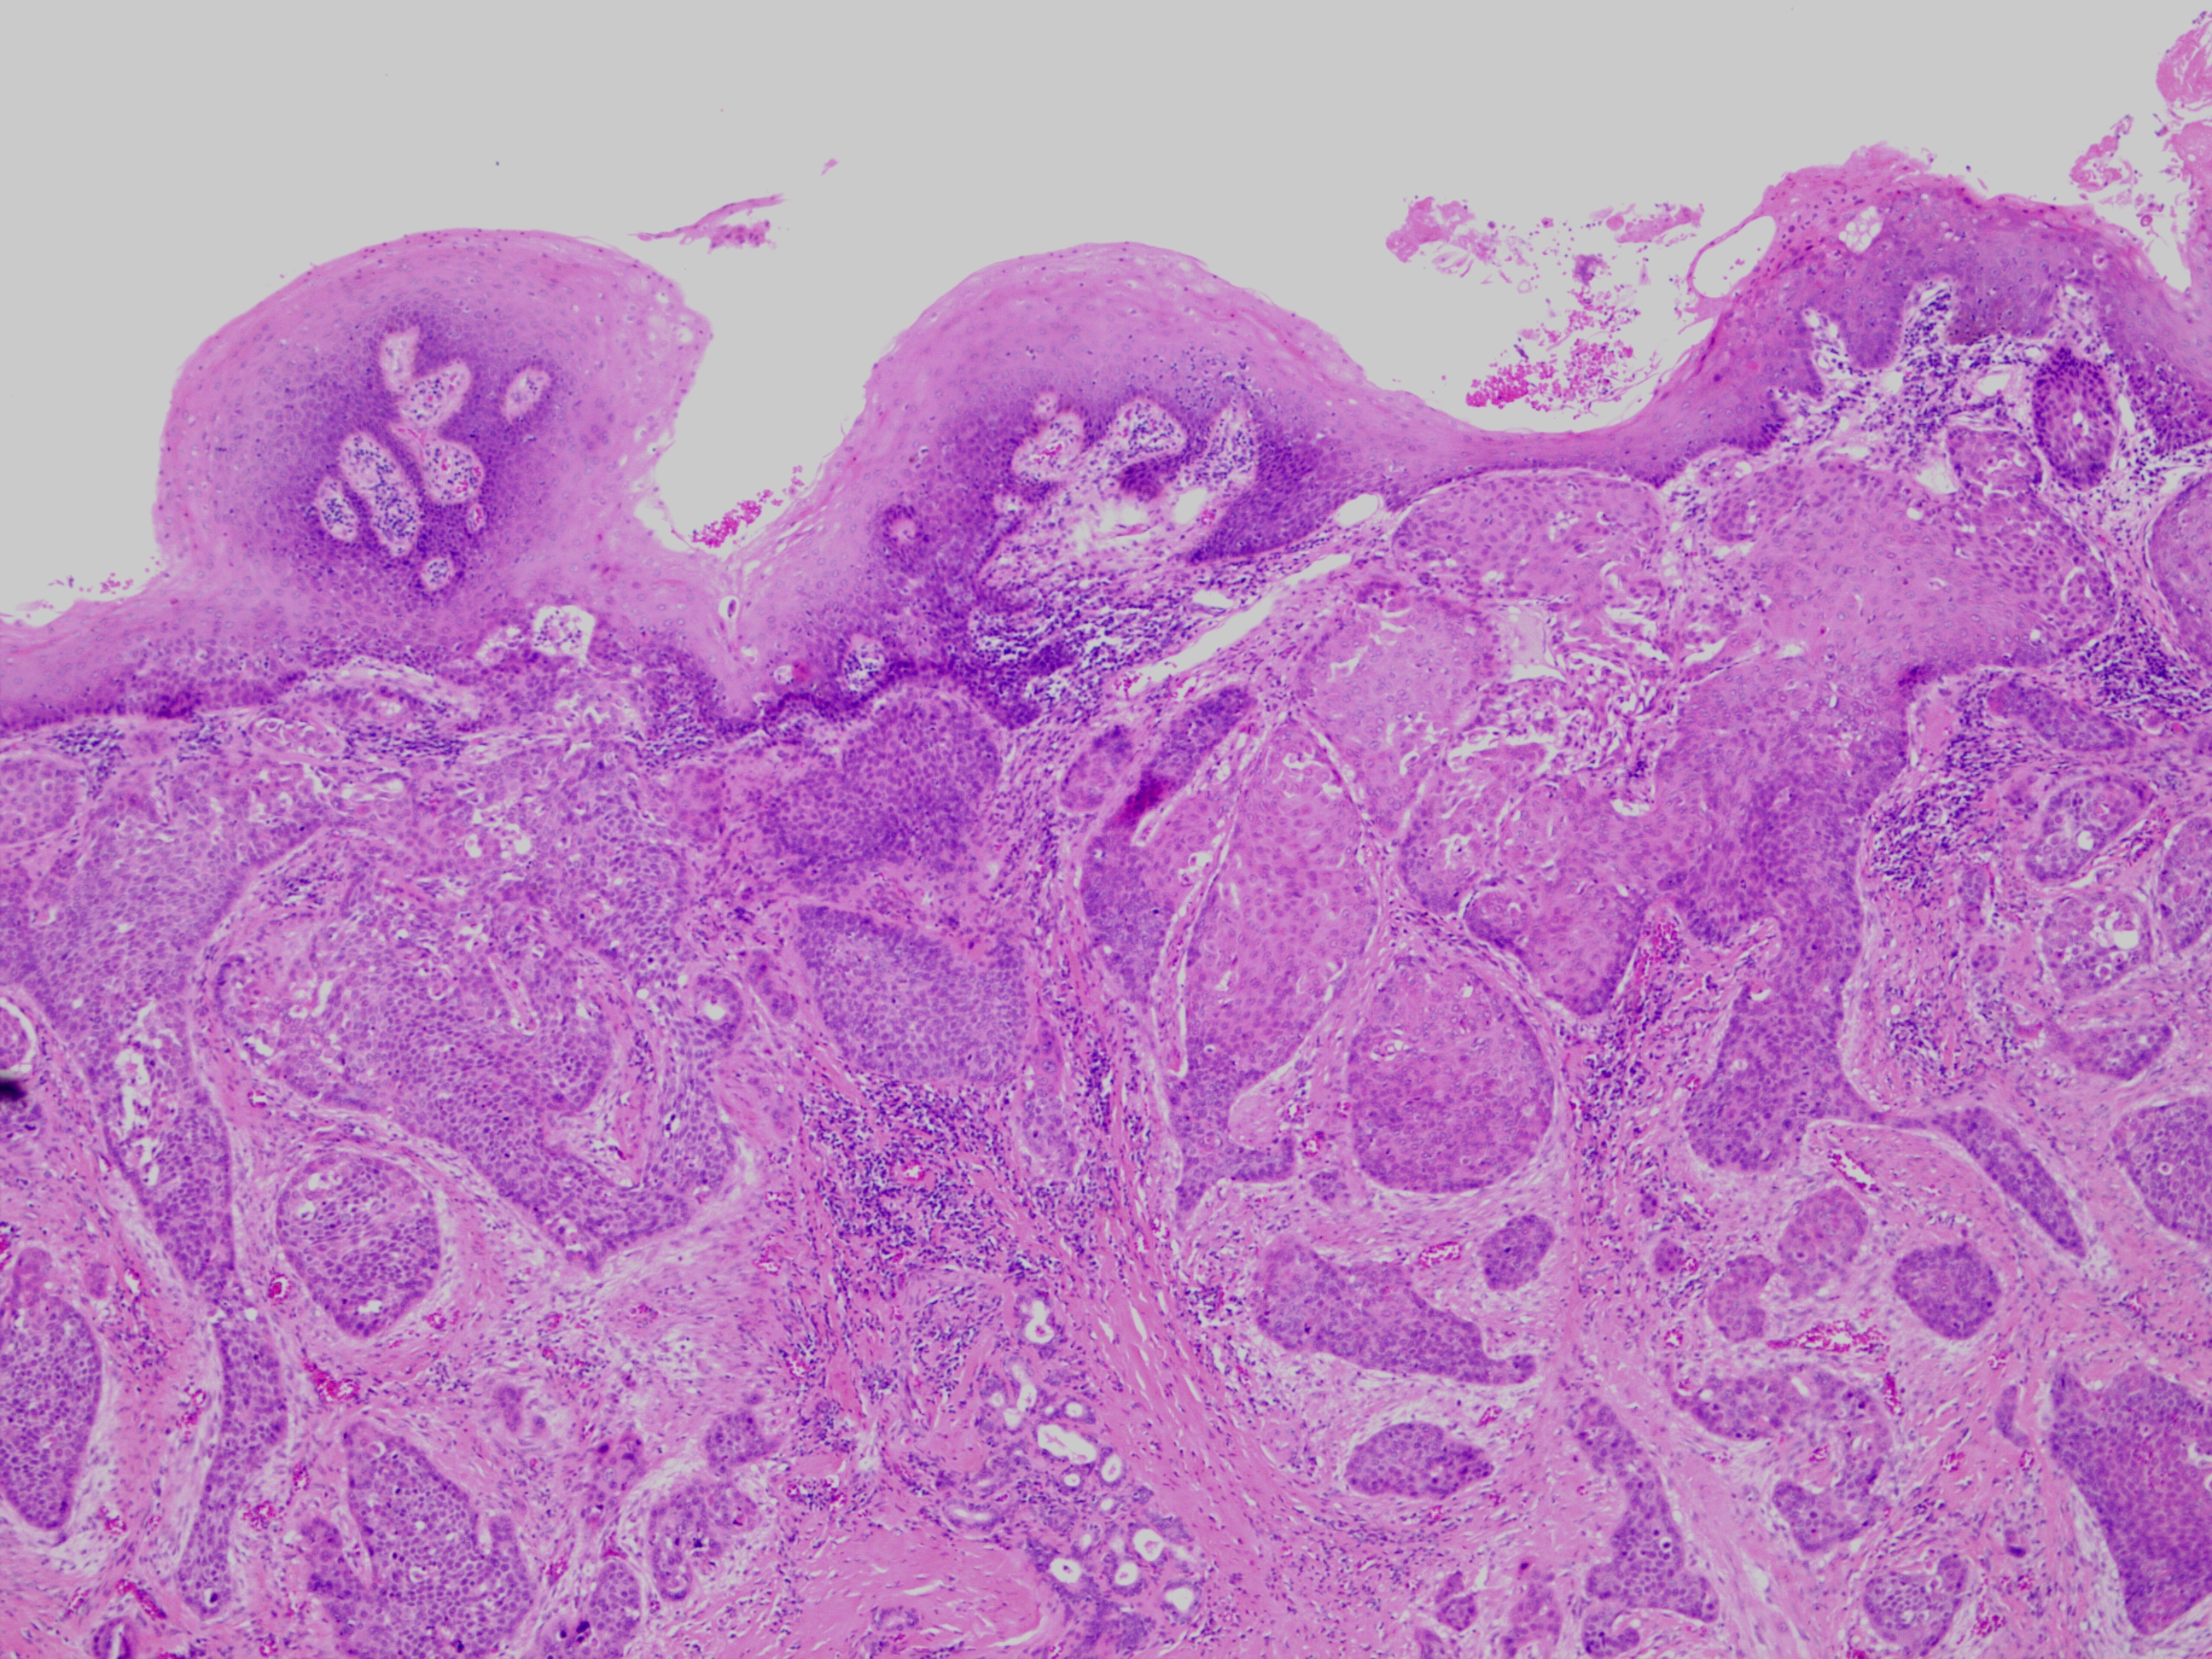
Above: 4x objective.
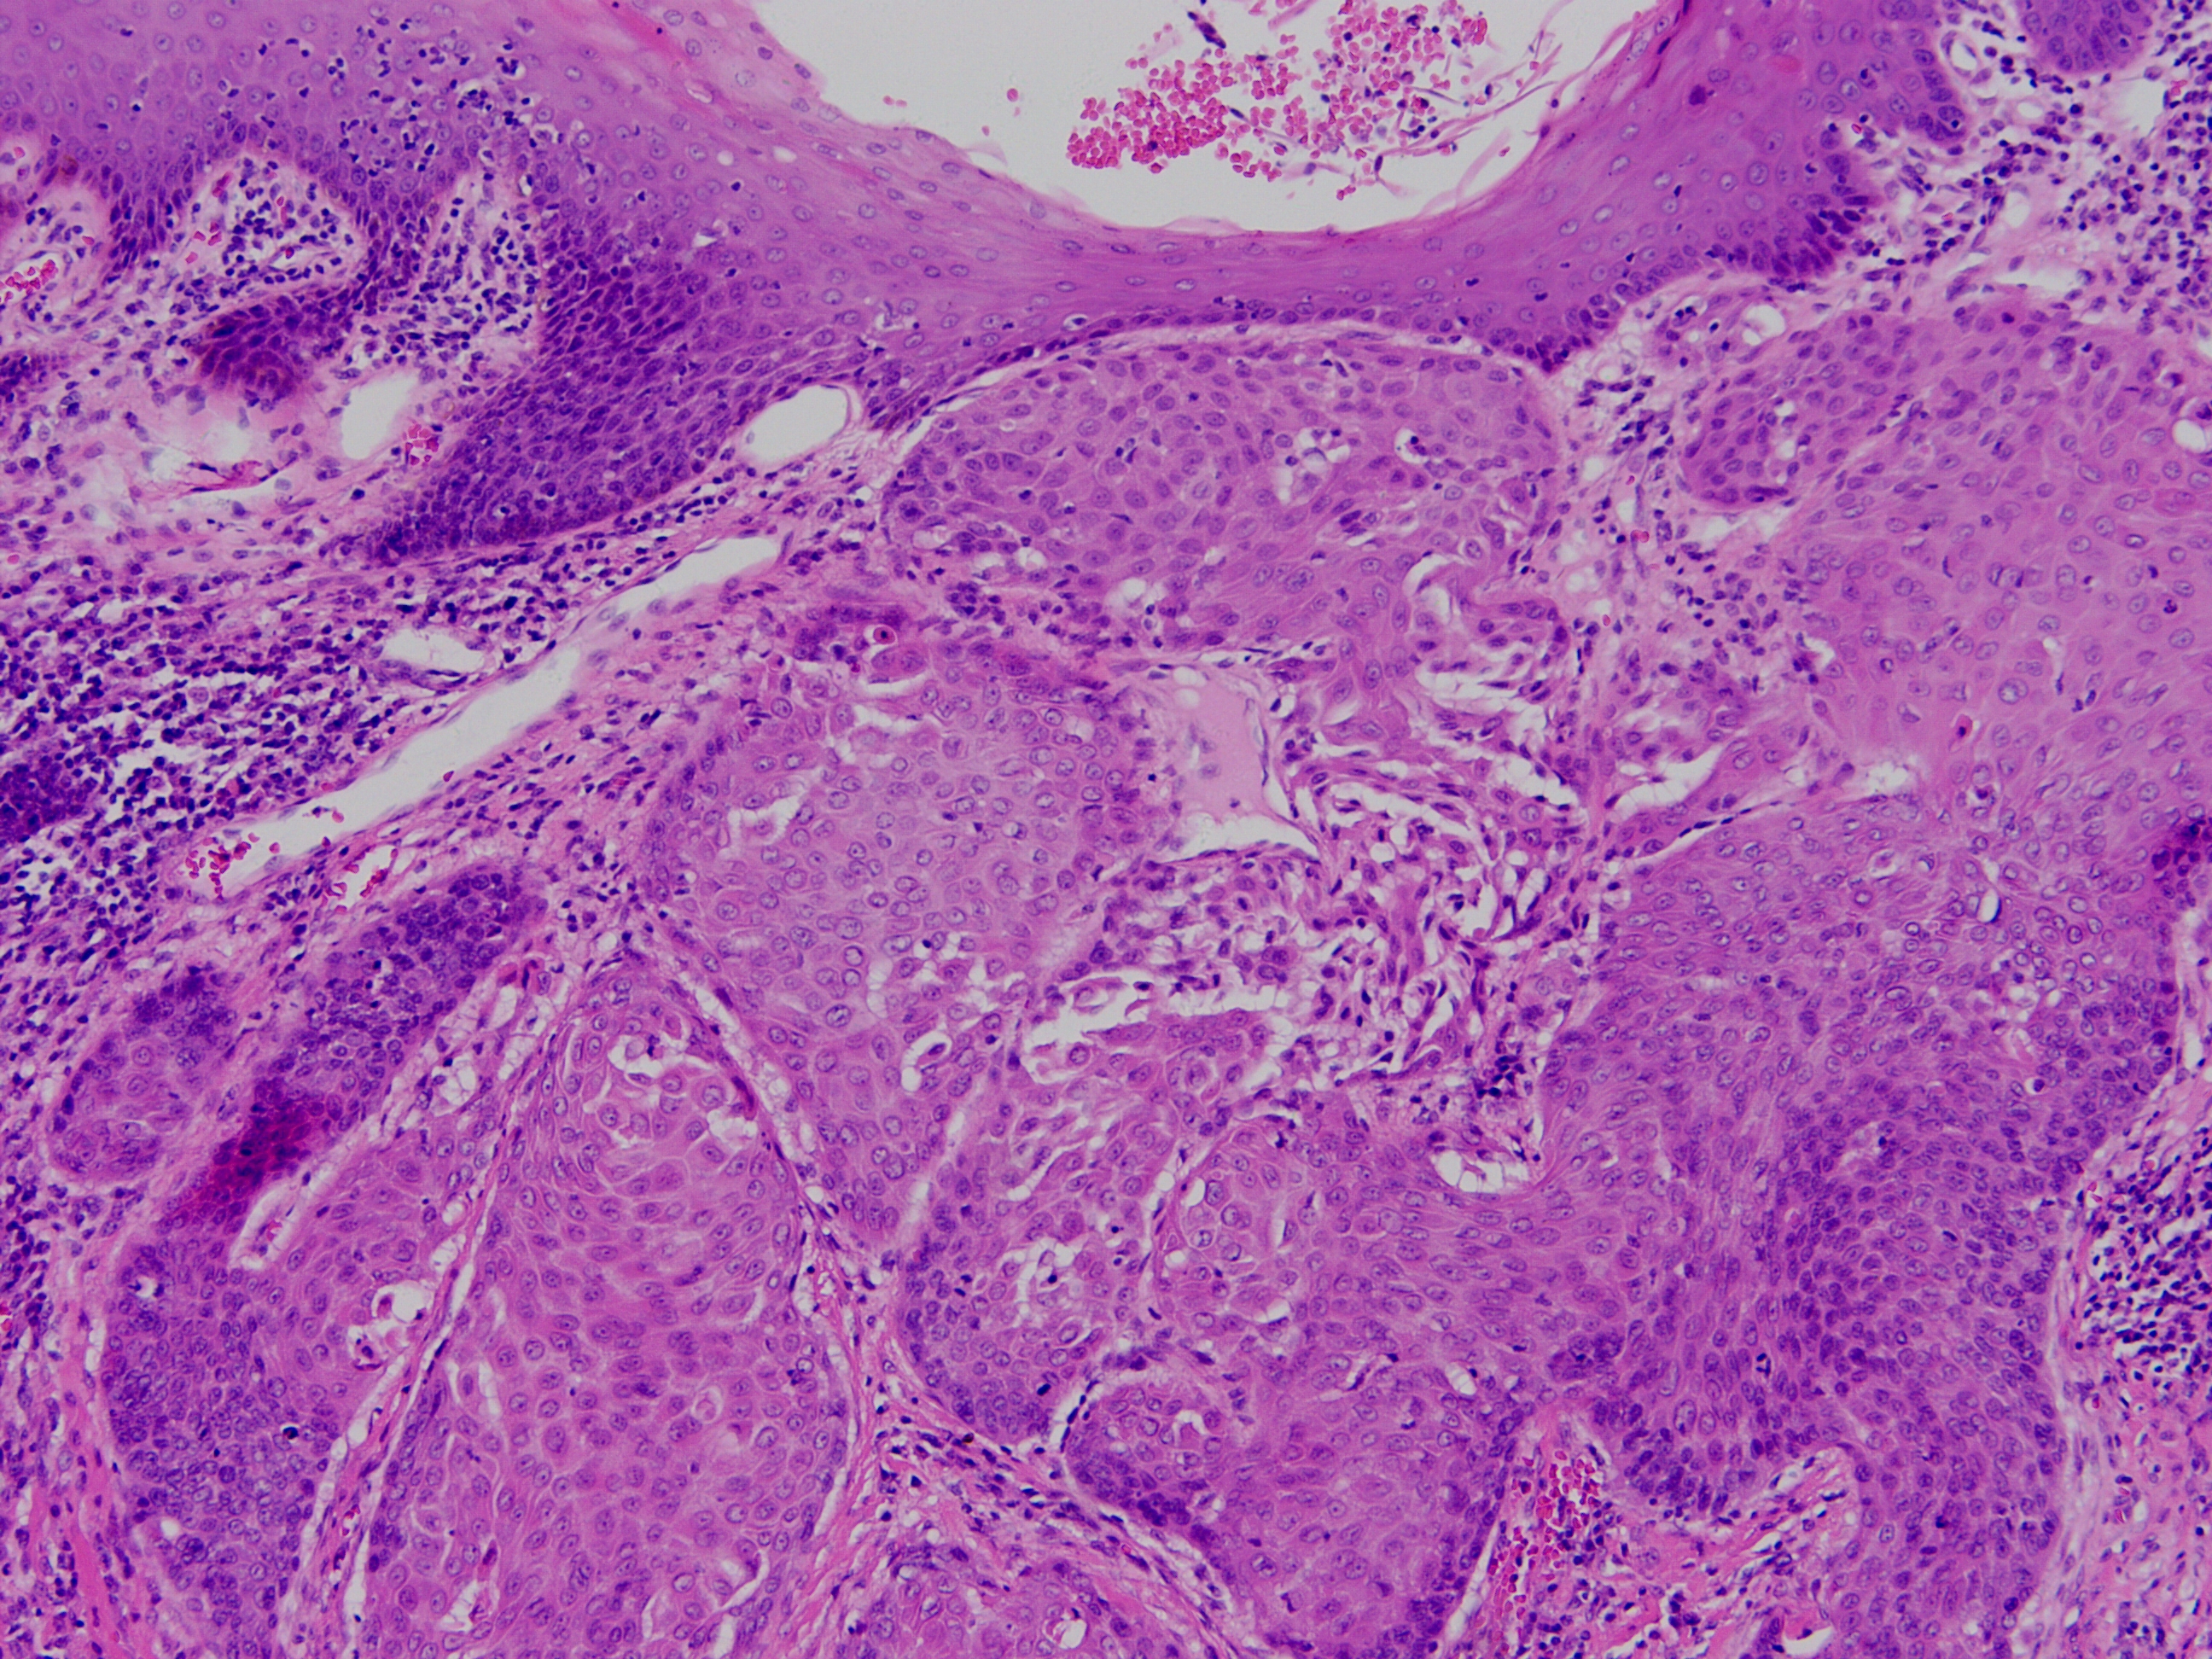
Above: 10x objective.
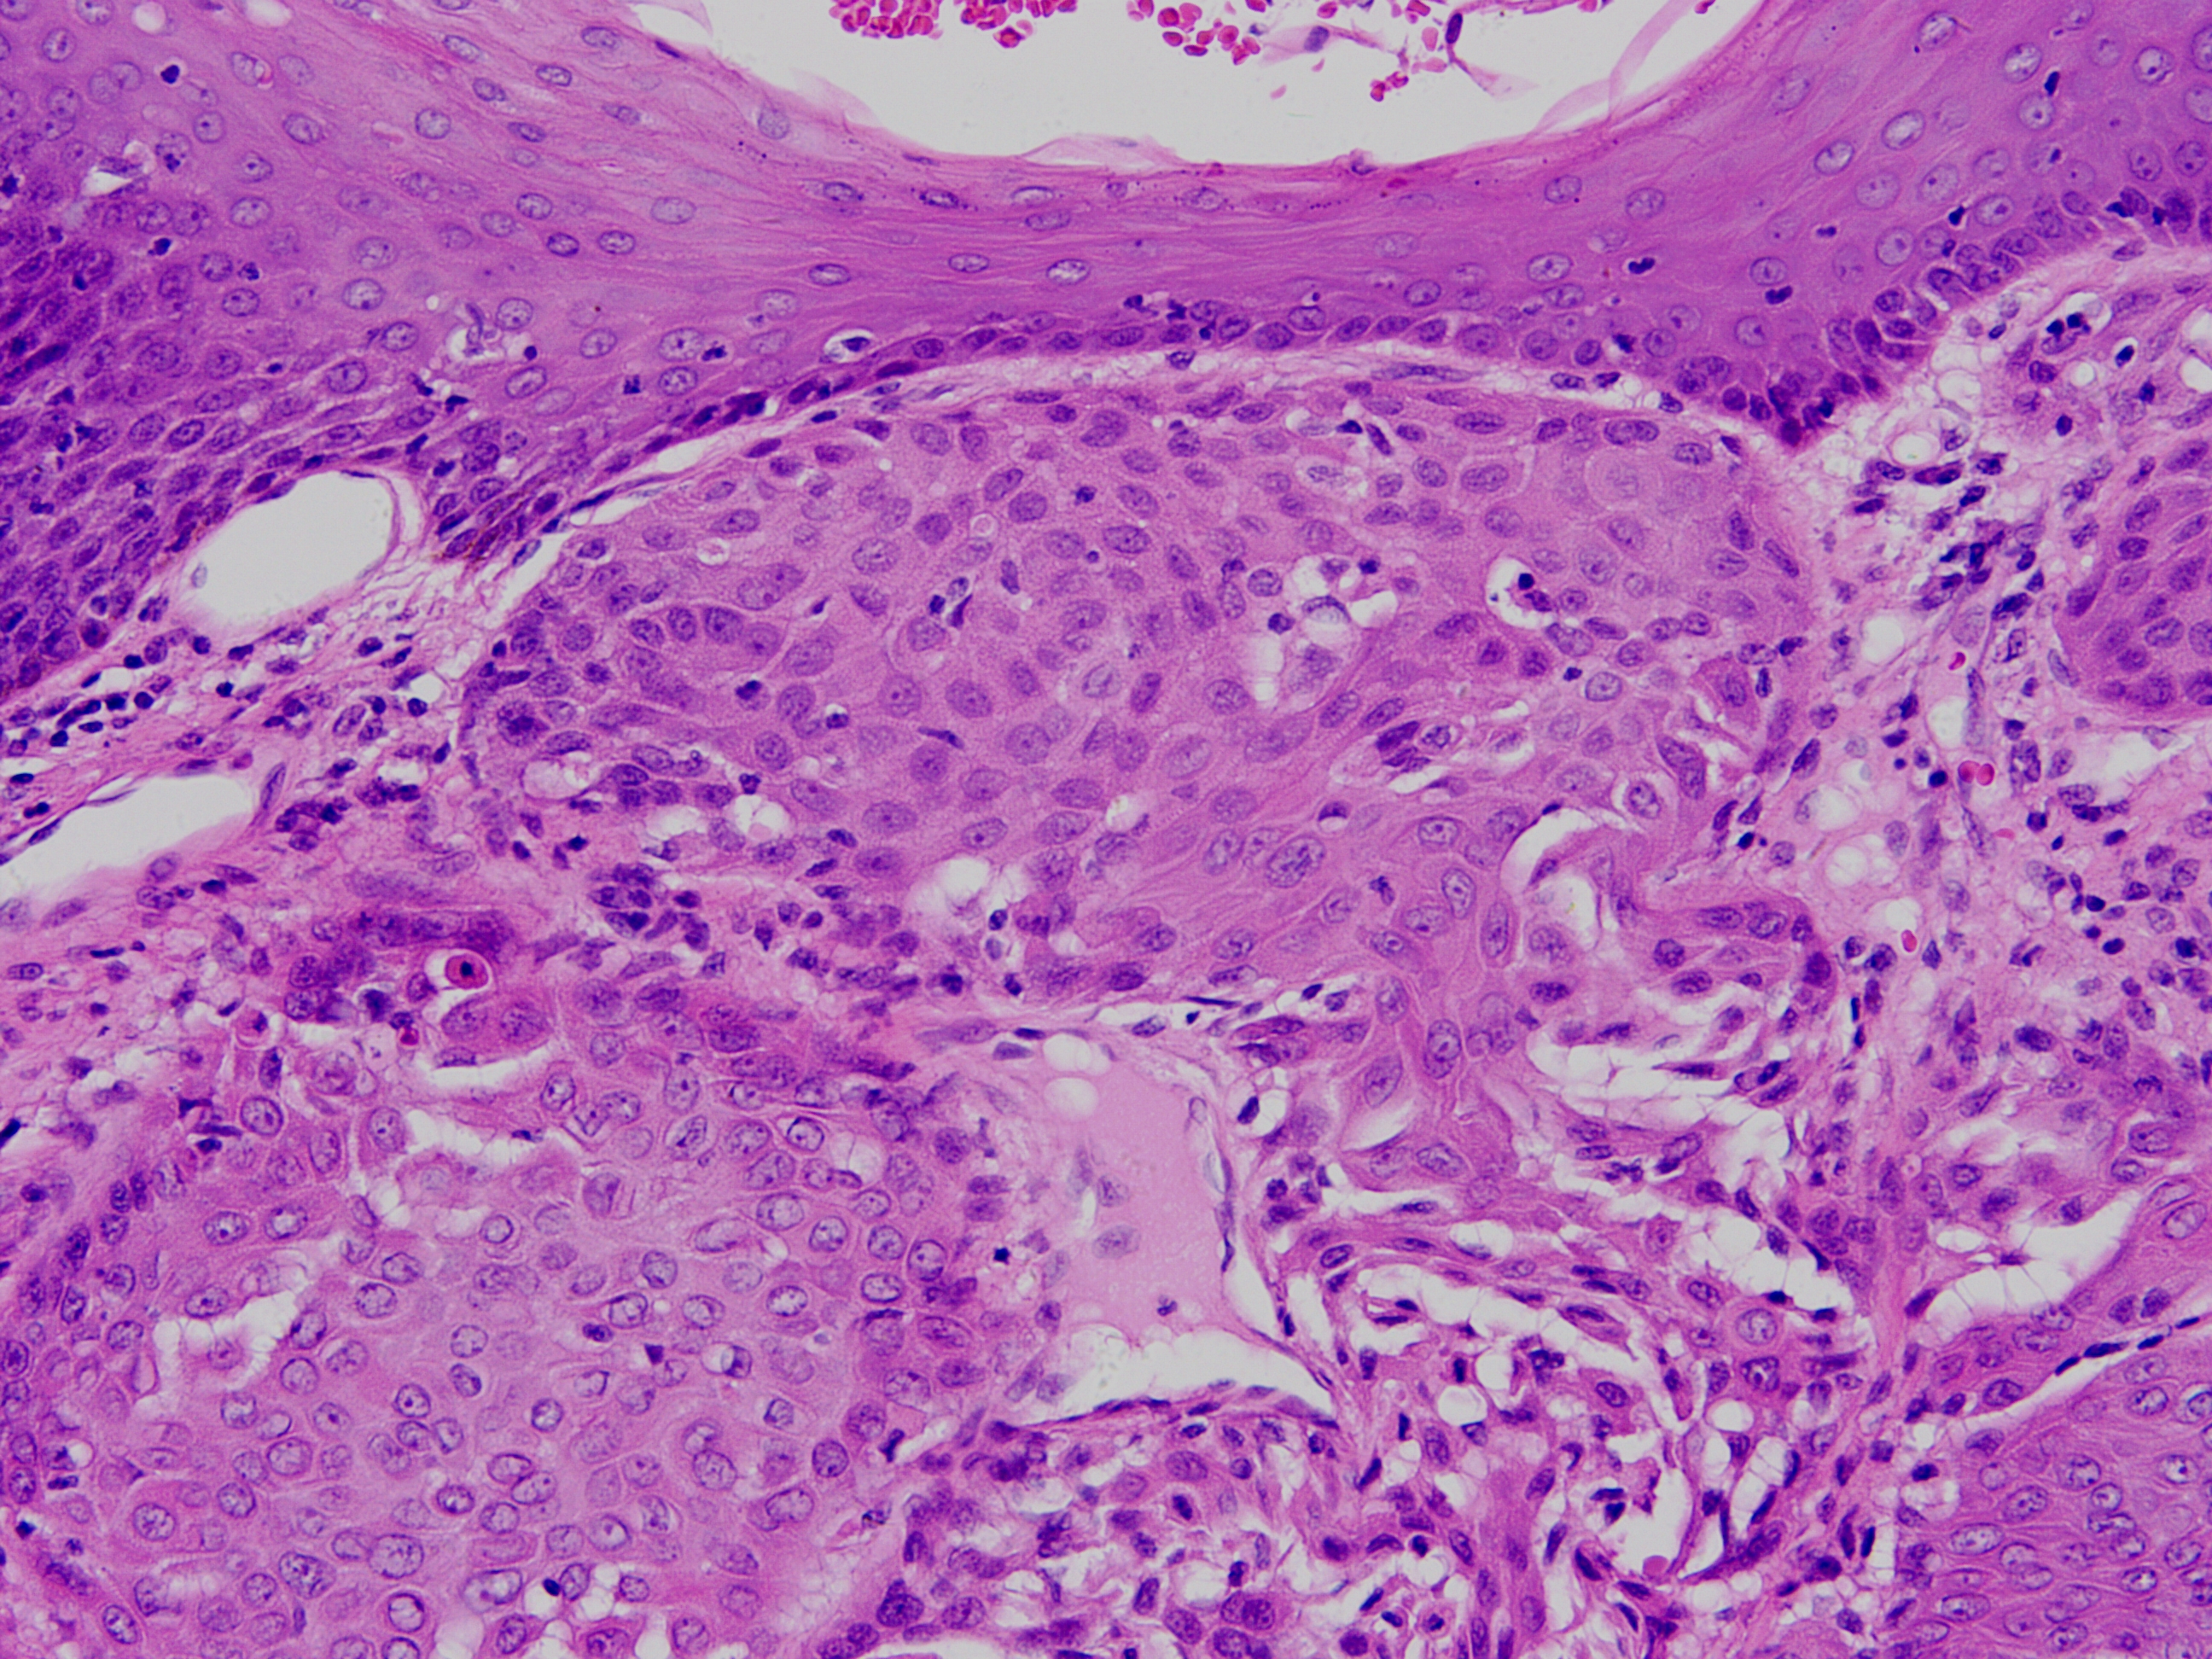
Above: 20x objective.
Hematoxylin and eosin section from the tongue, with the lesion photographed through the microscope.
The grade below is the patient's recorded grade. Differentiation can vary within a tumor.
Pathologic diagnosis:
Squamous cell carcinoma, poorly differentiated.